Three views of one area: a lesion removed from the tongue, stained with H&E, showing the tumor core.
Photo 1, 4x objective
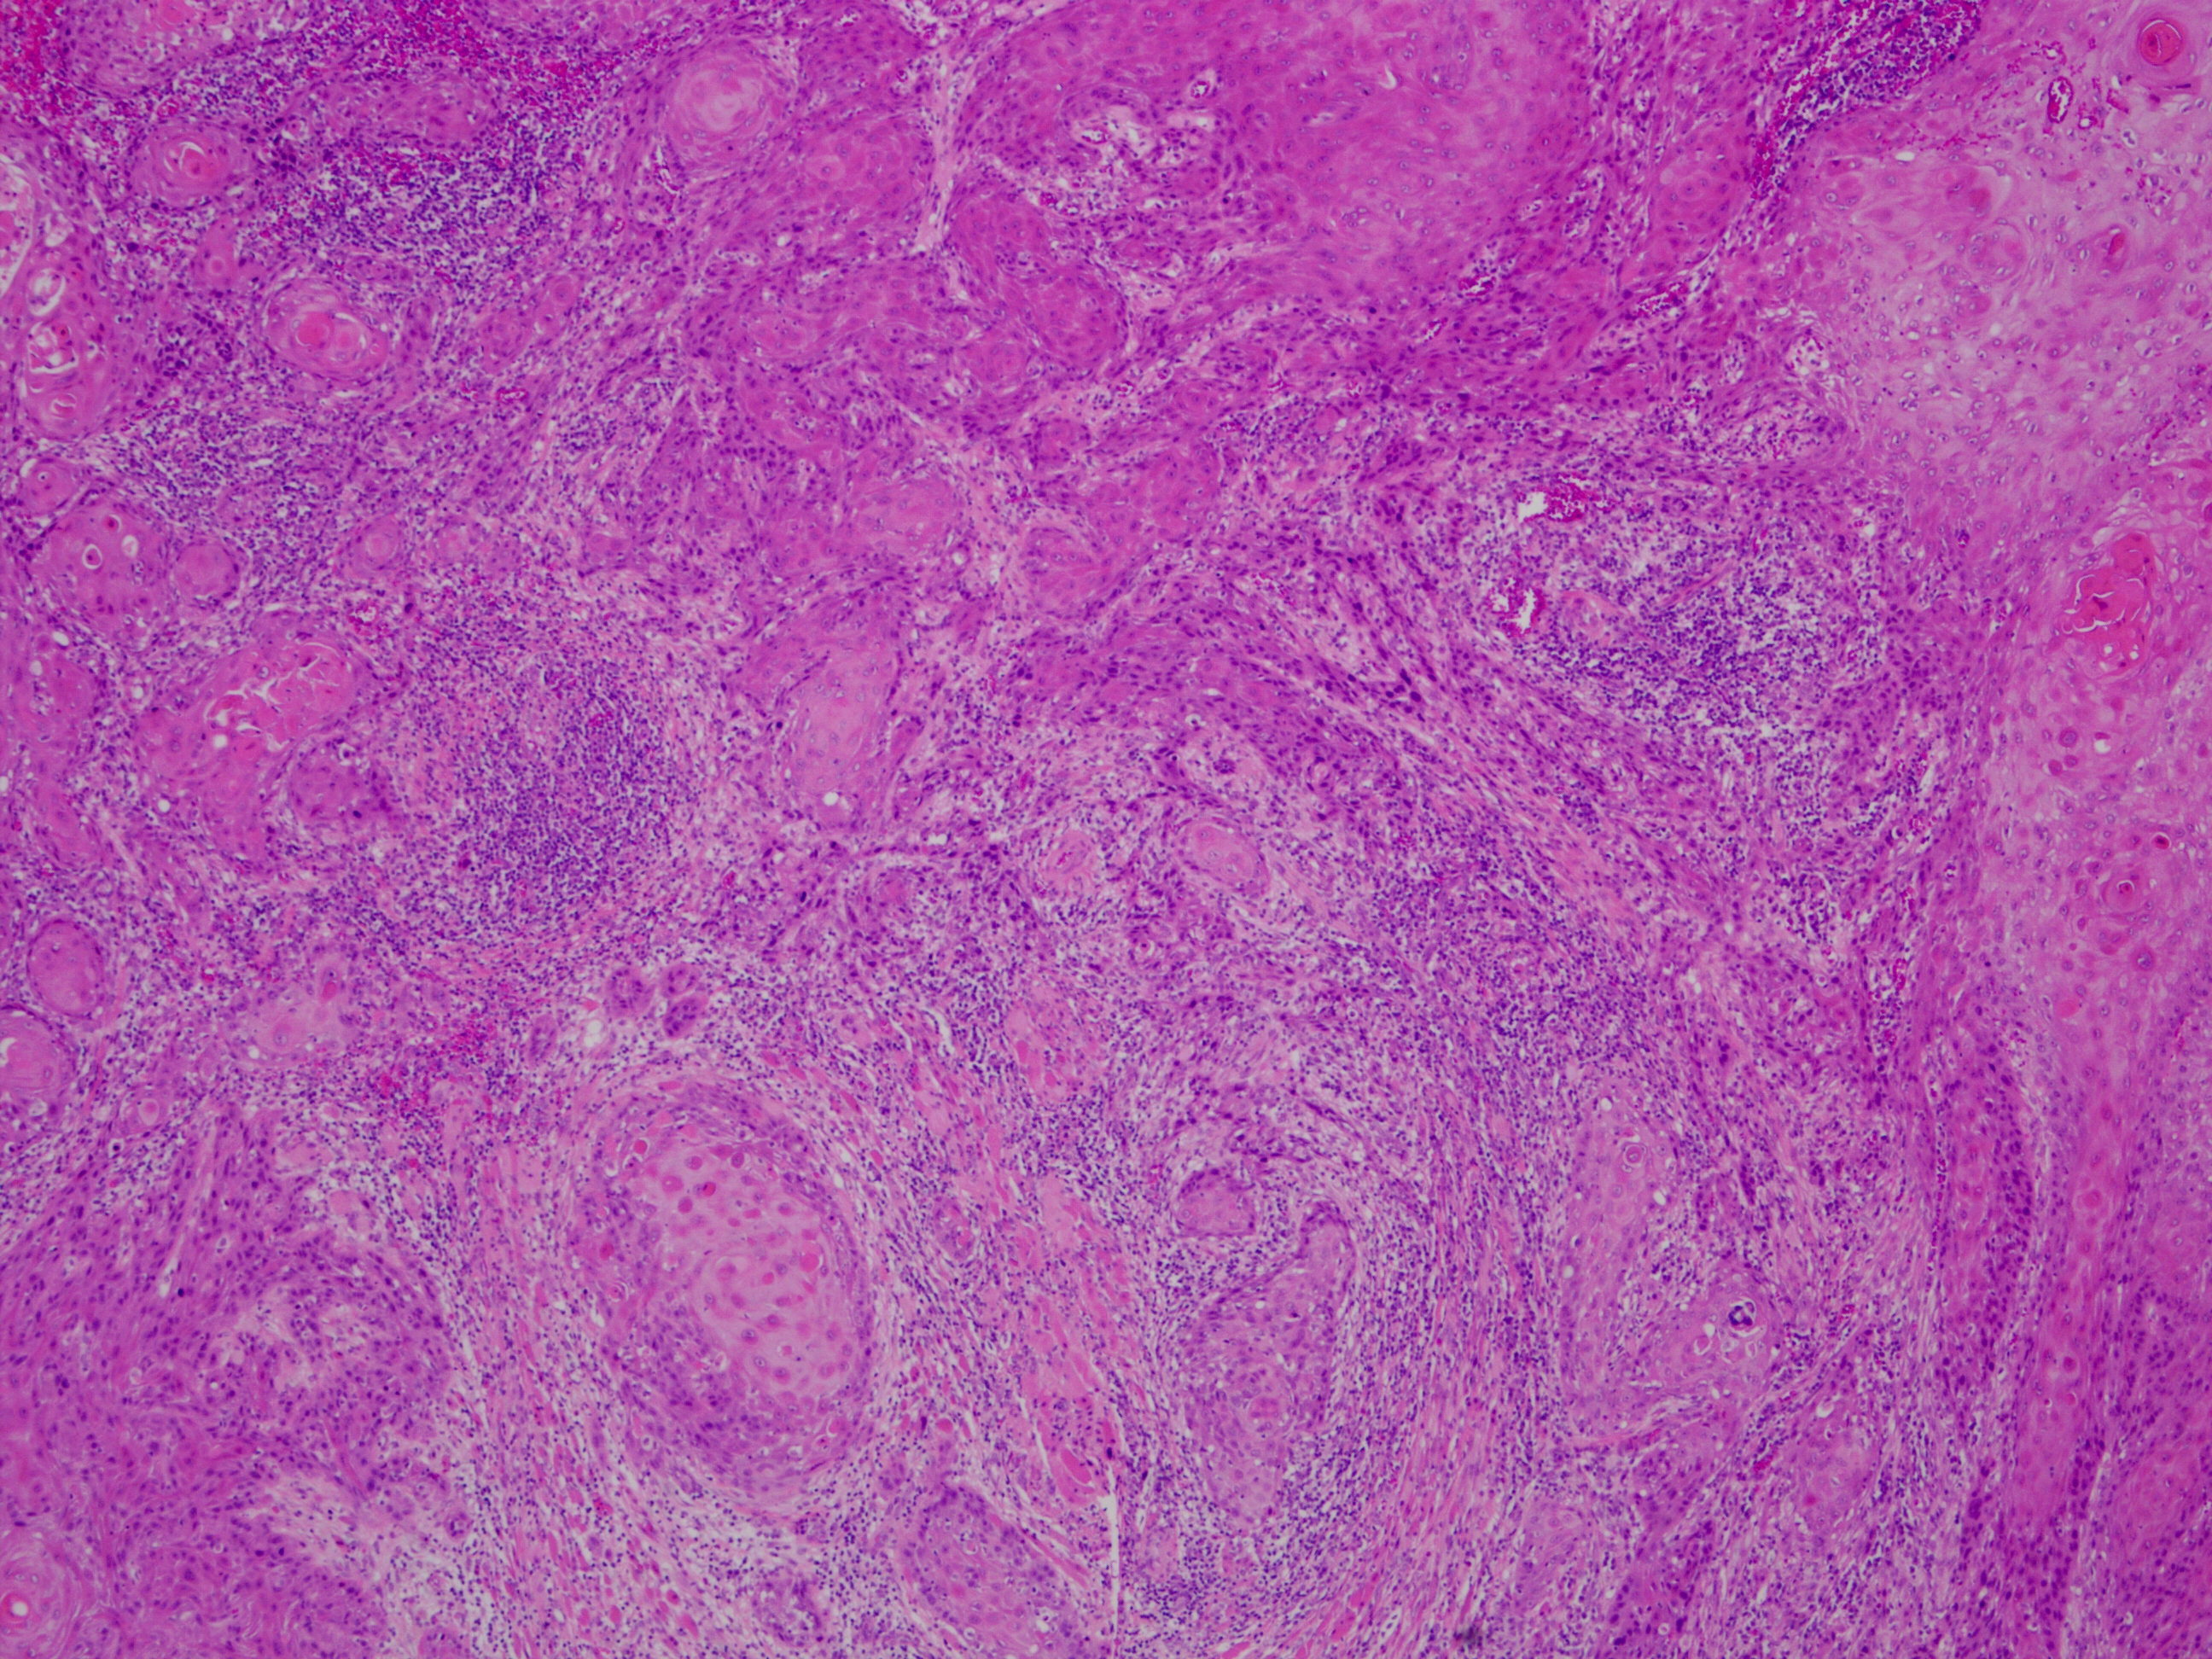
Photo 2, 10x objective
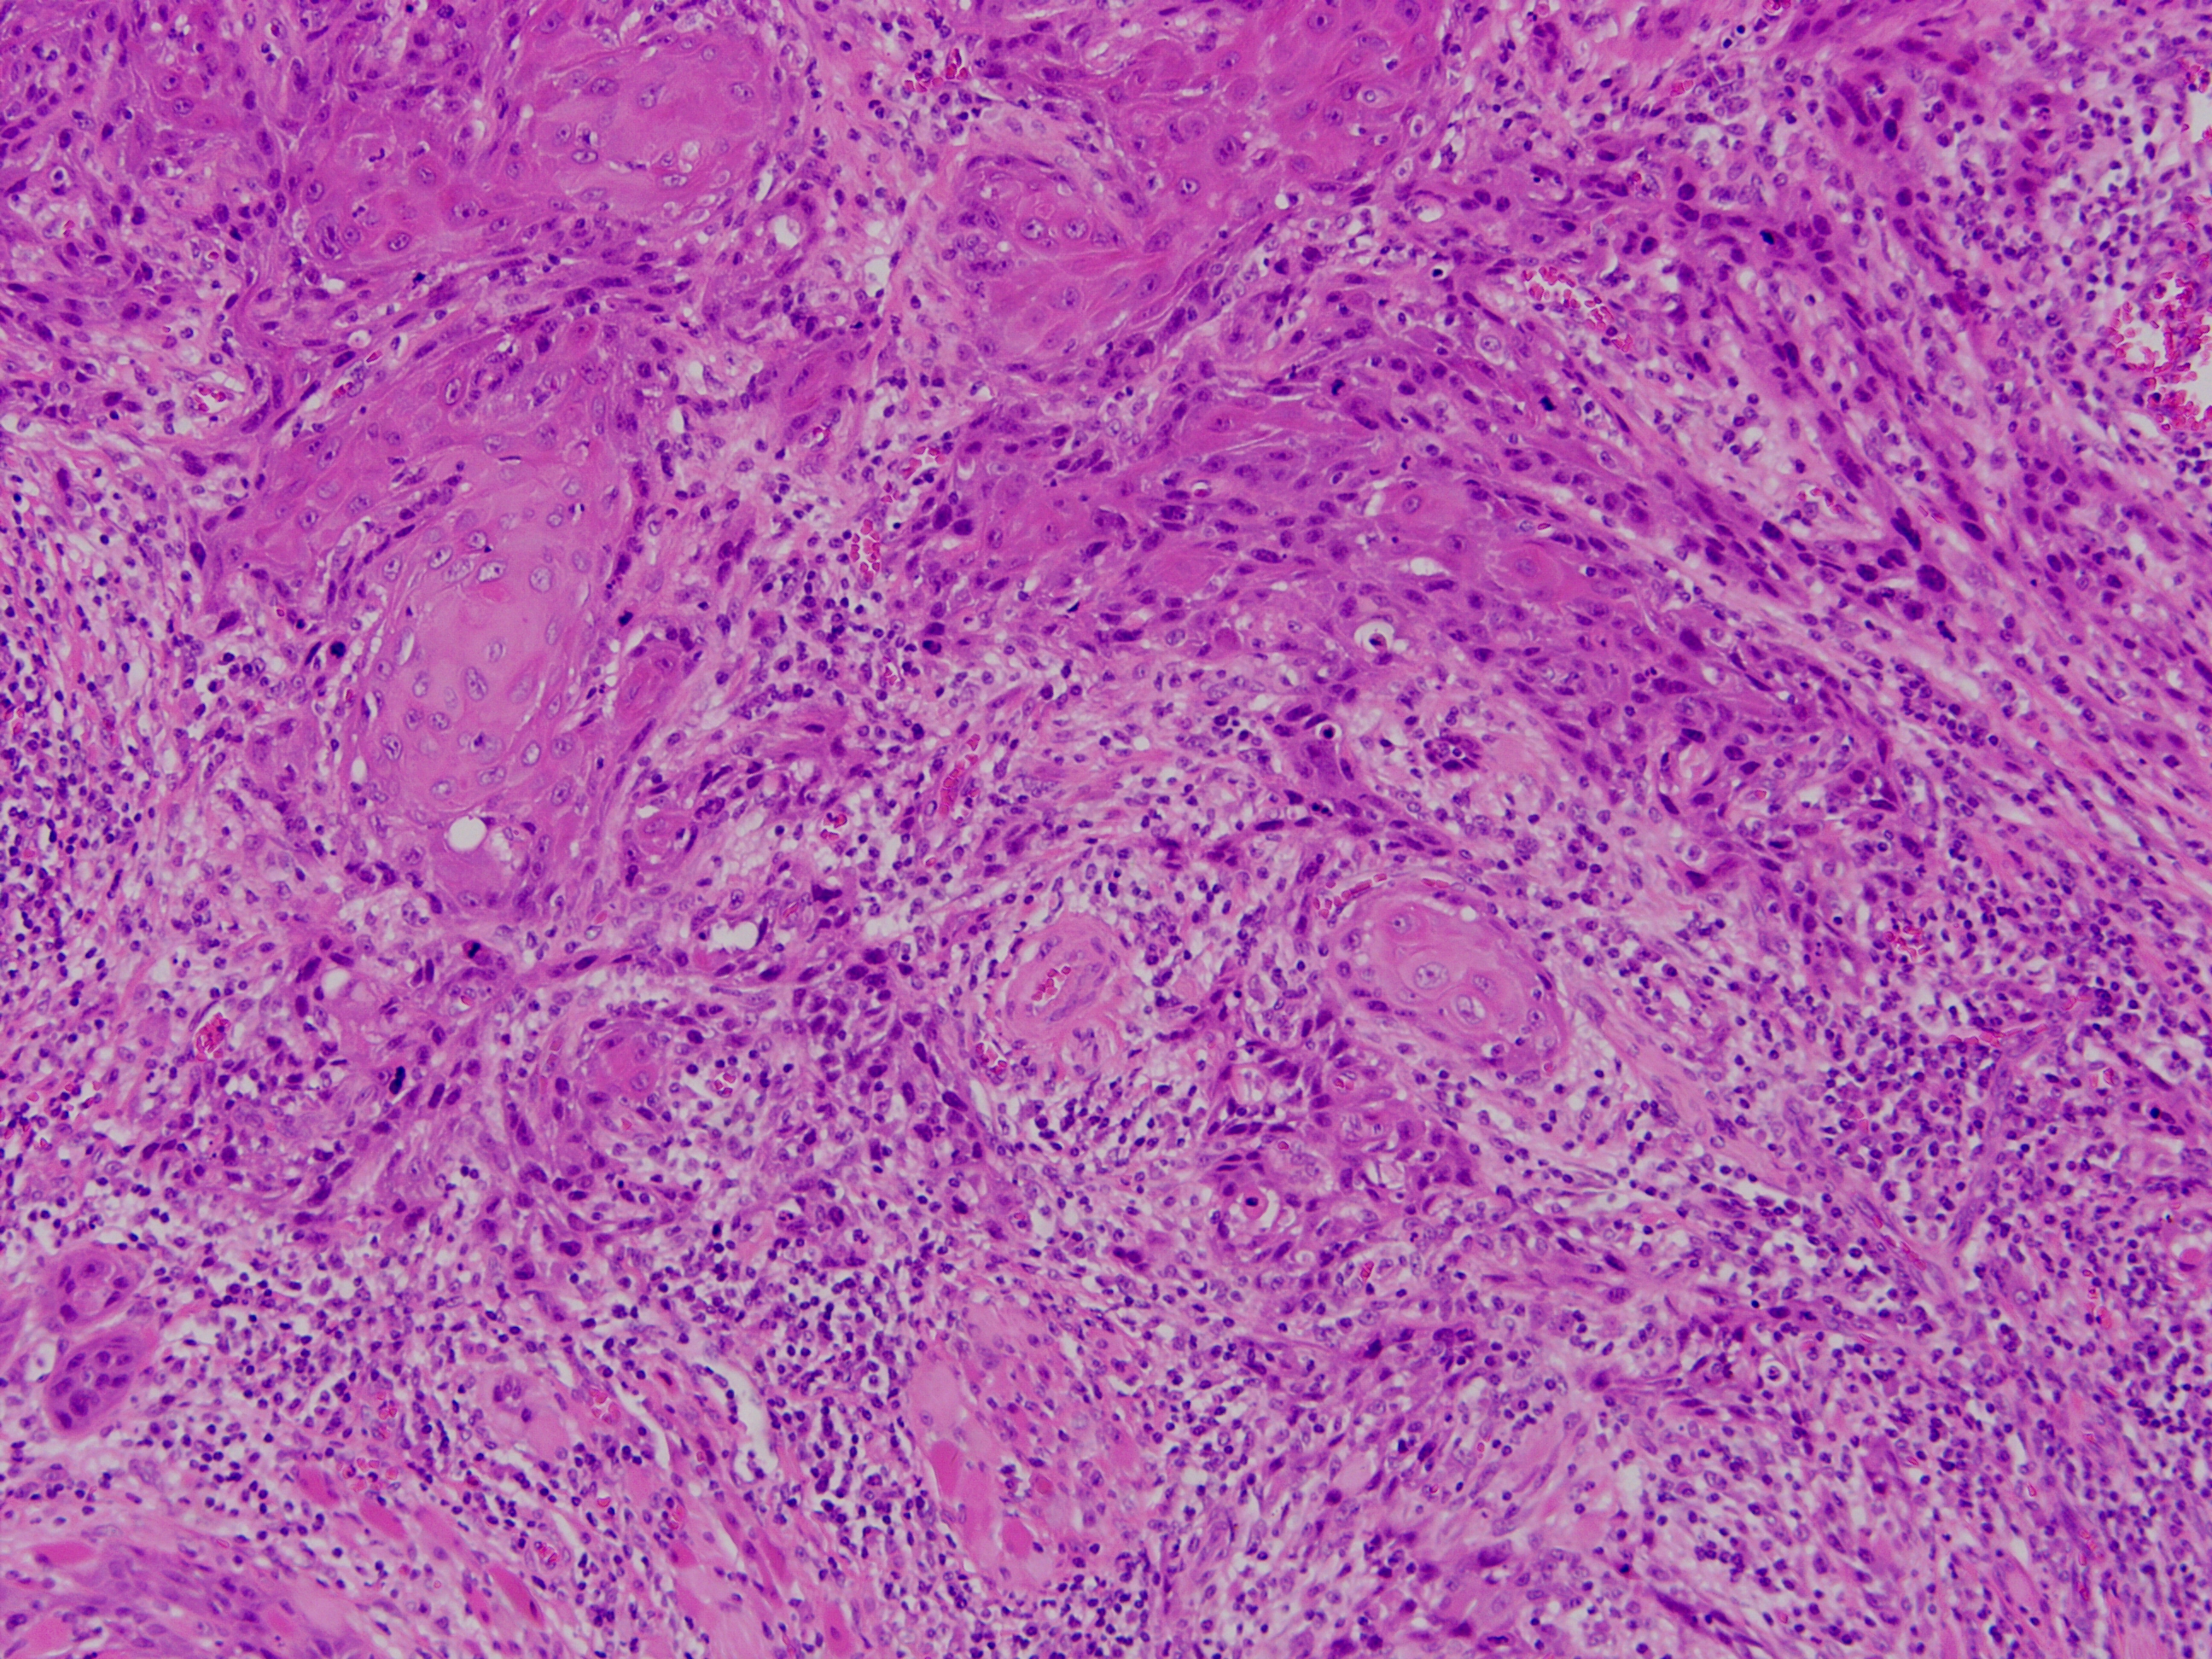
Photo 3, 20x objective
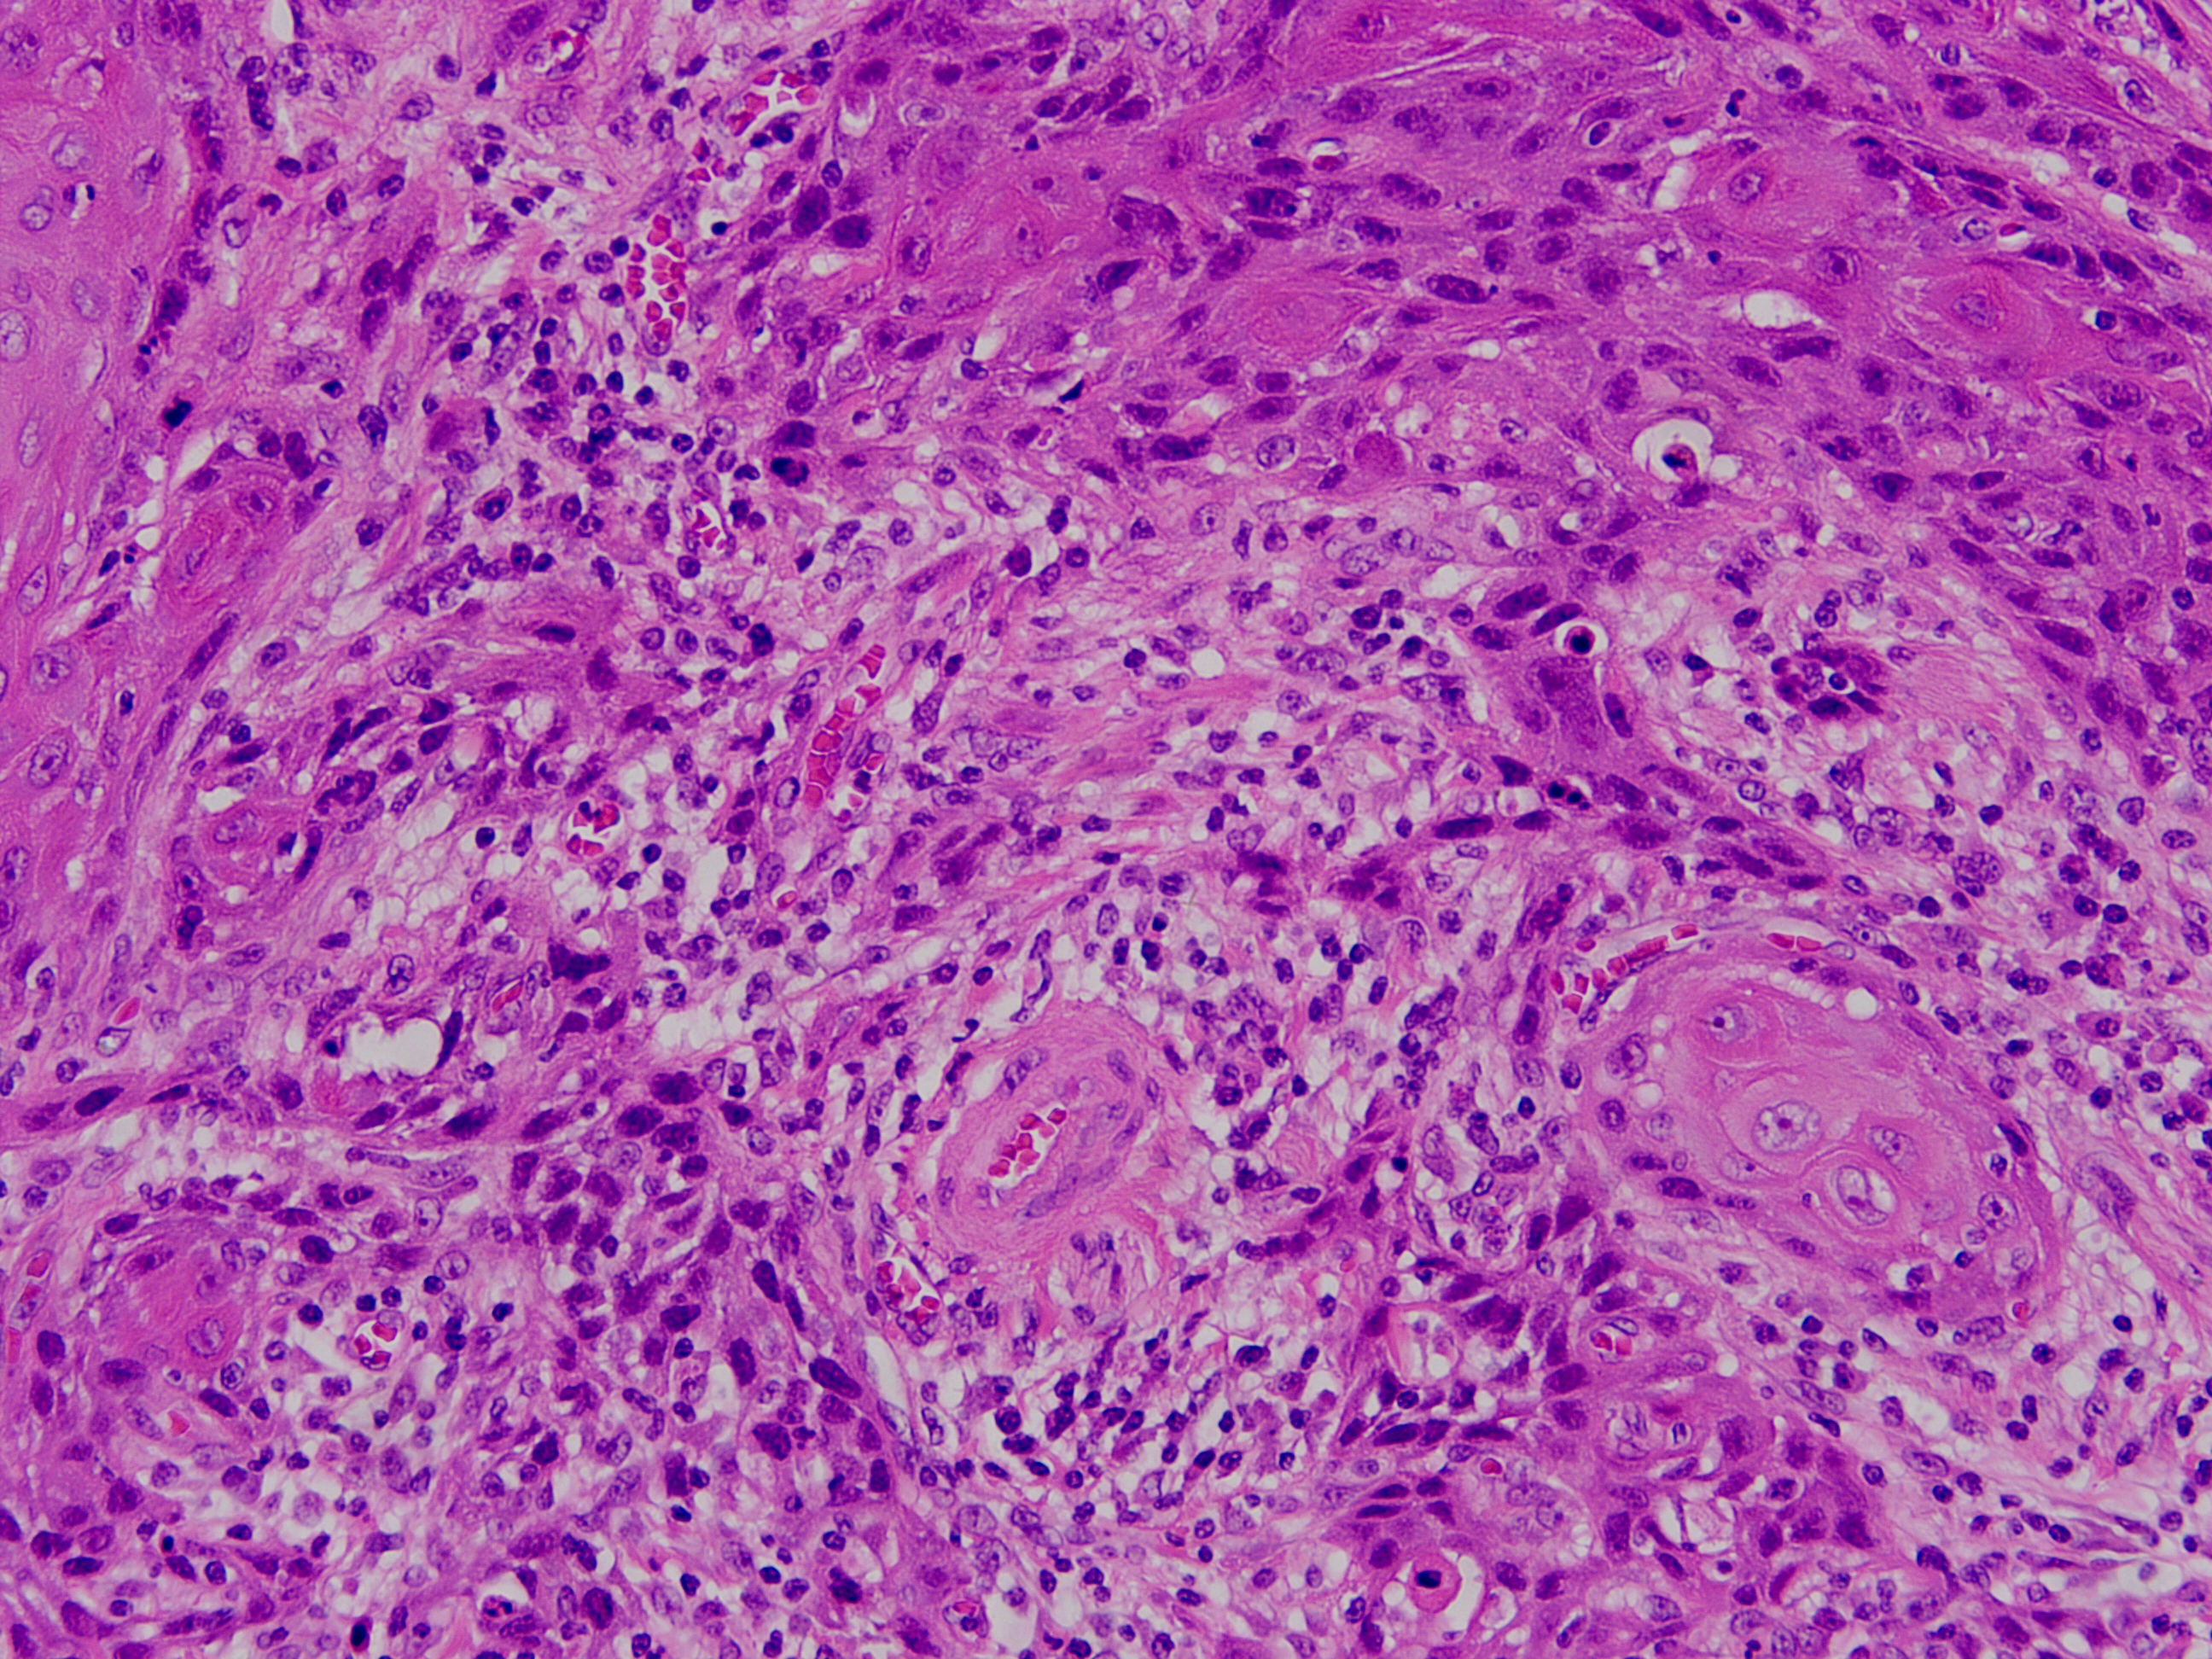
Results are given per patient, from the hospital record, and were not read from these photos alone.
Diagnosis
Squamous cell carcinoma, well differentiated.
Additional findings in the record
There is no record of perineural invasion, vascular invasion or lymph node metastasis. The record gives the surgical margin as negative.